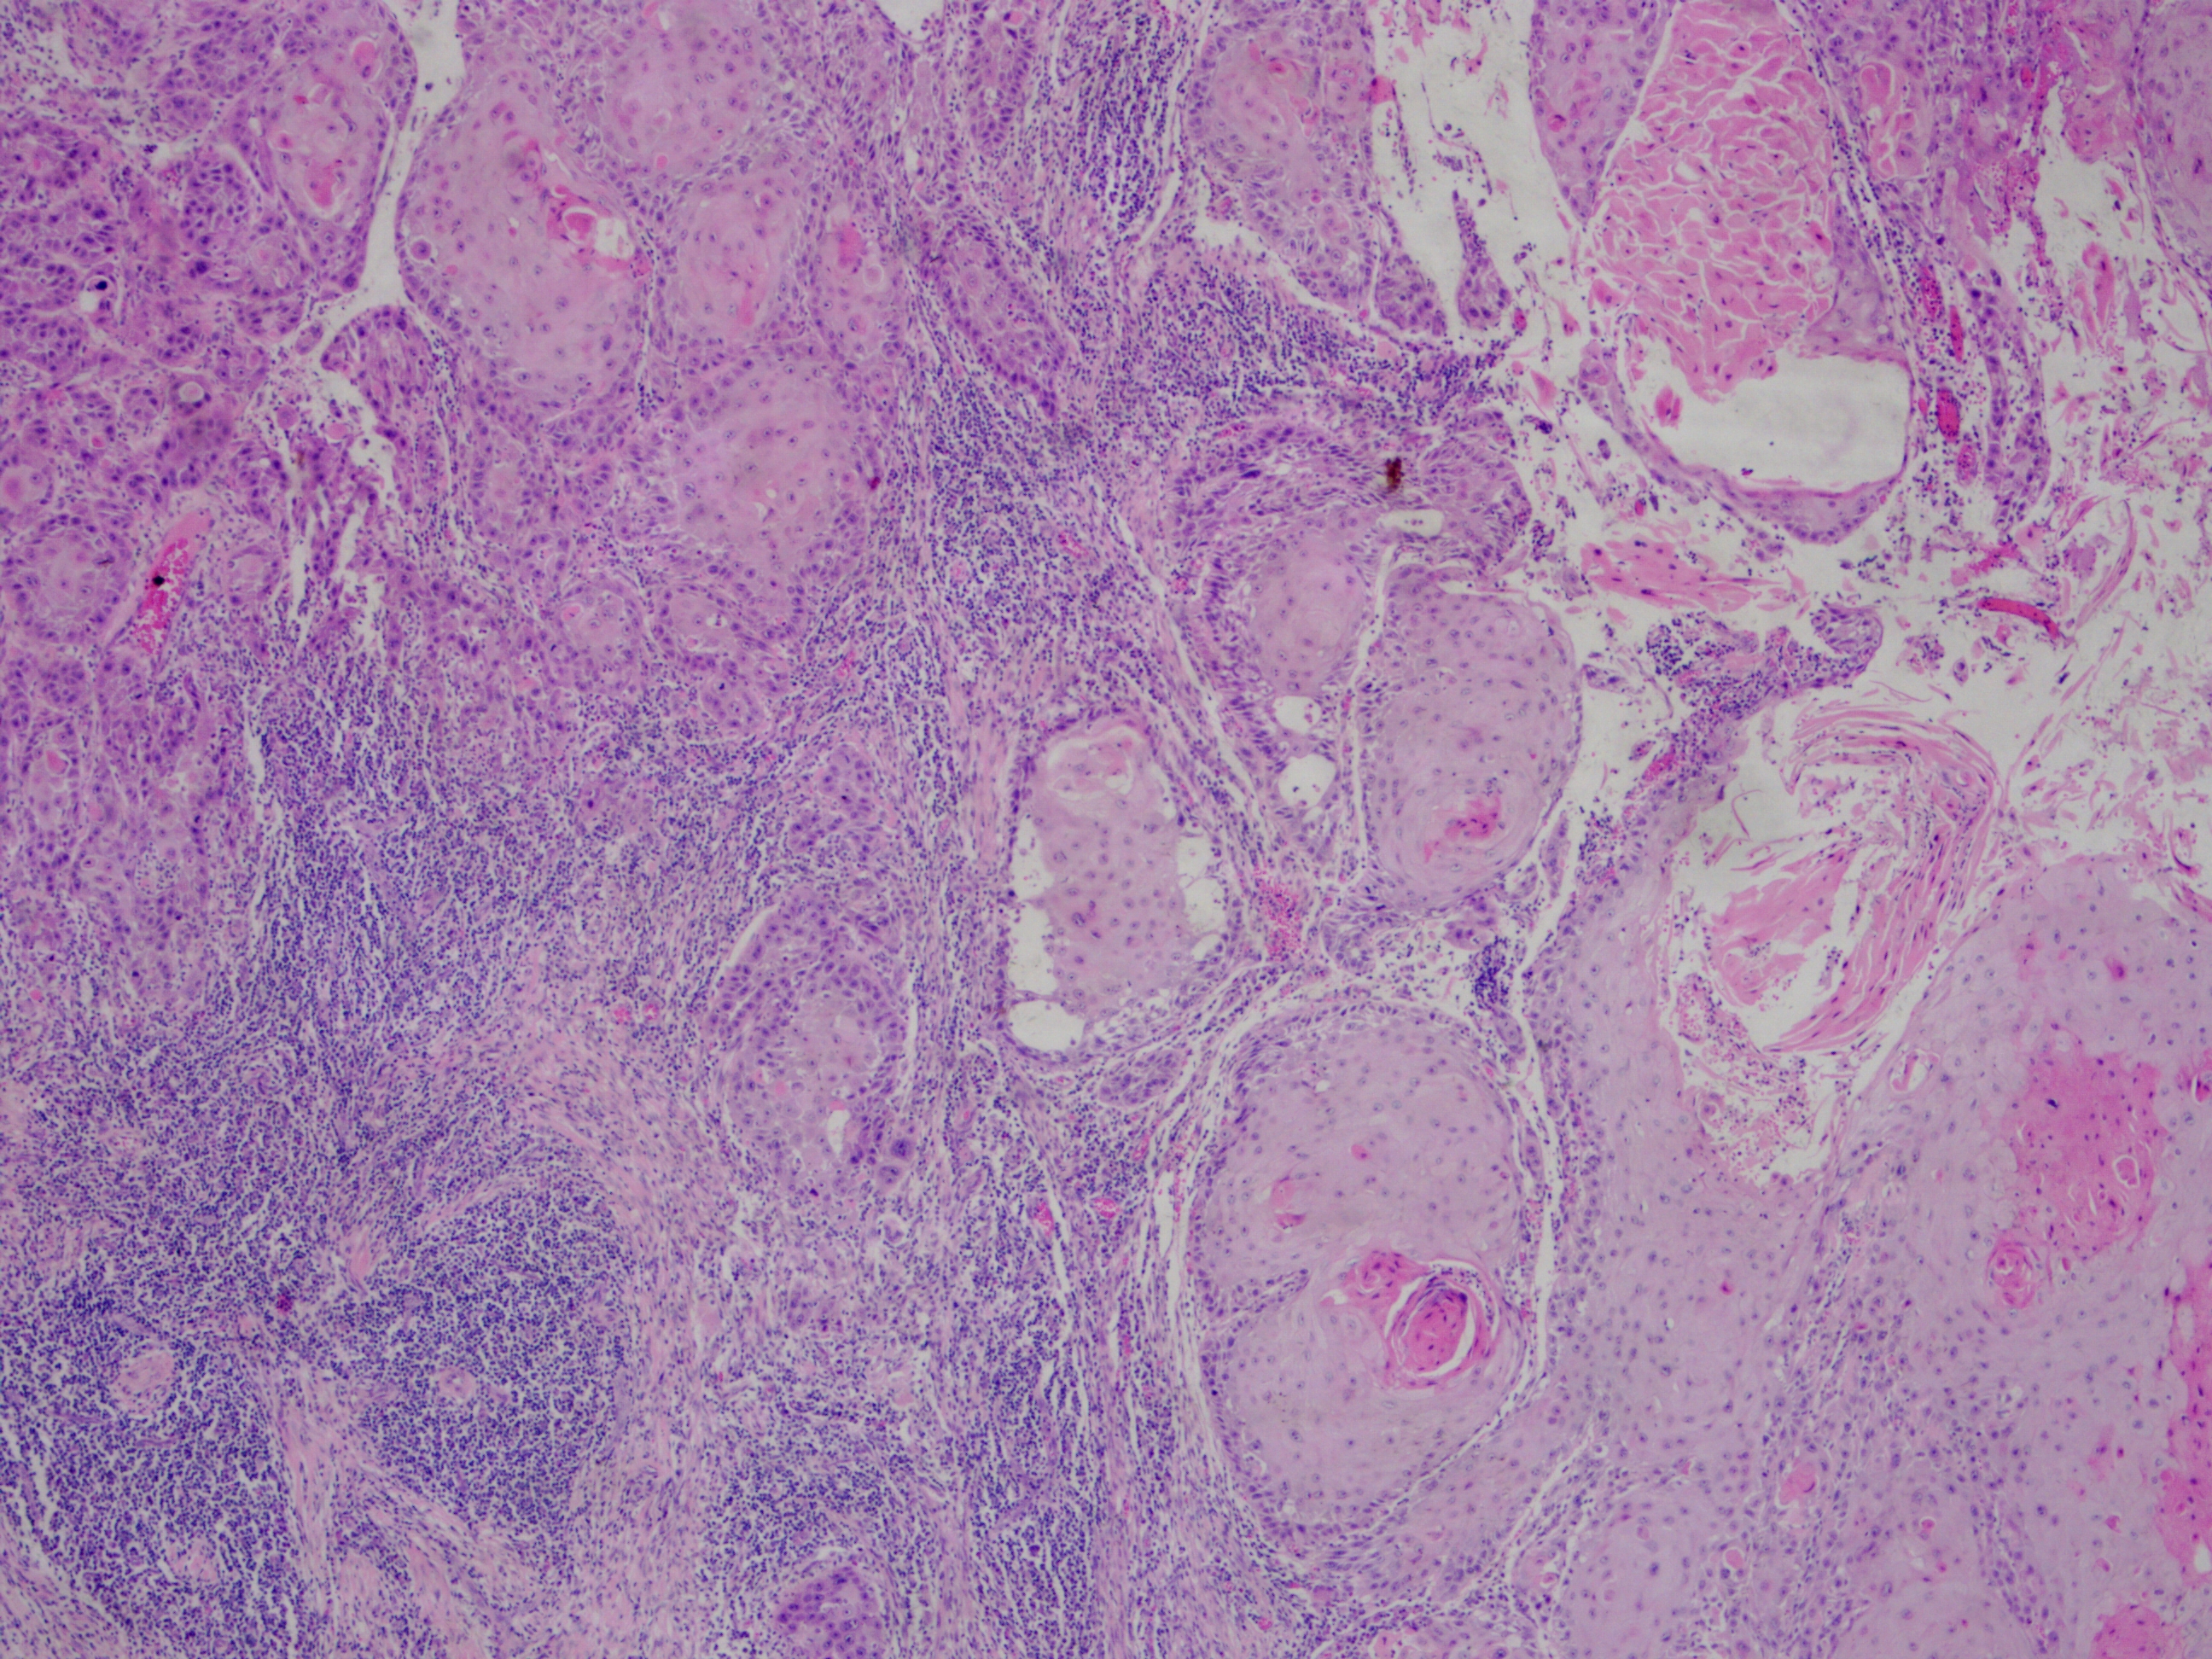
(H&E, original magnification x40)
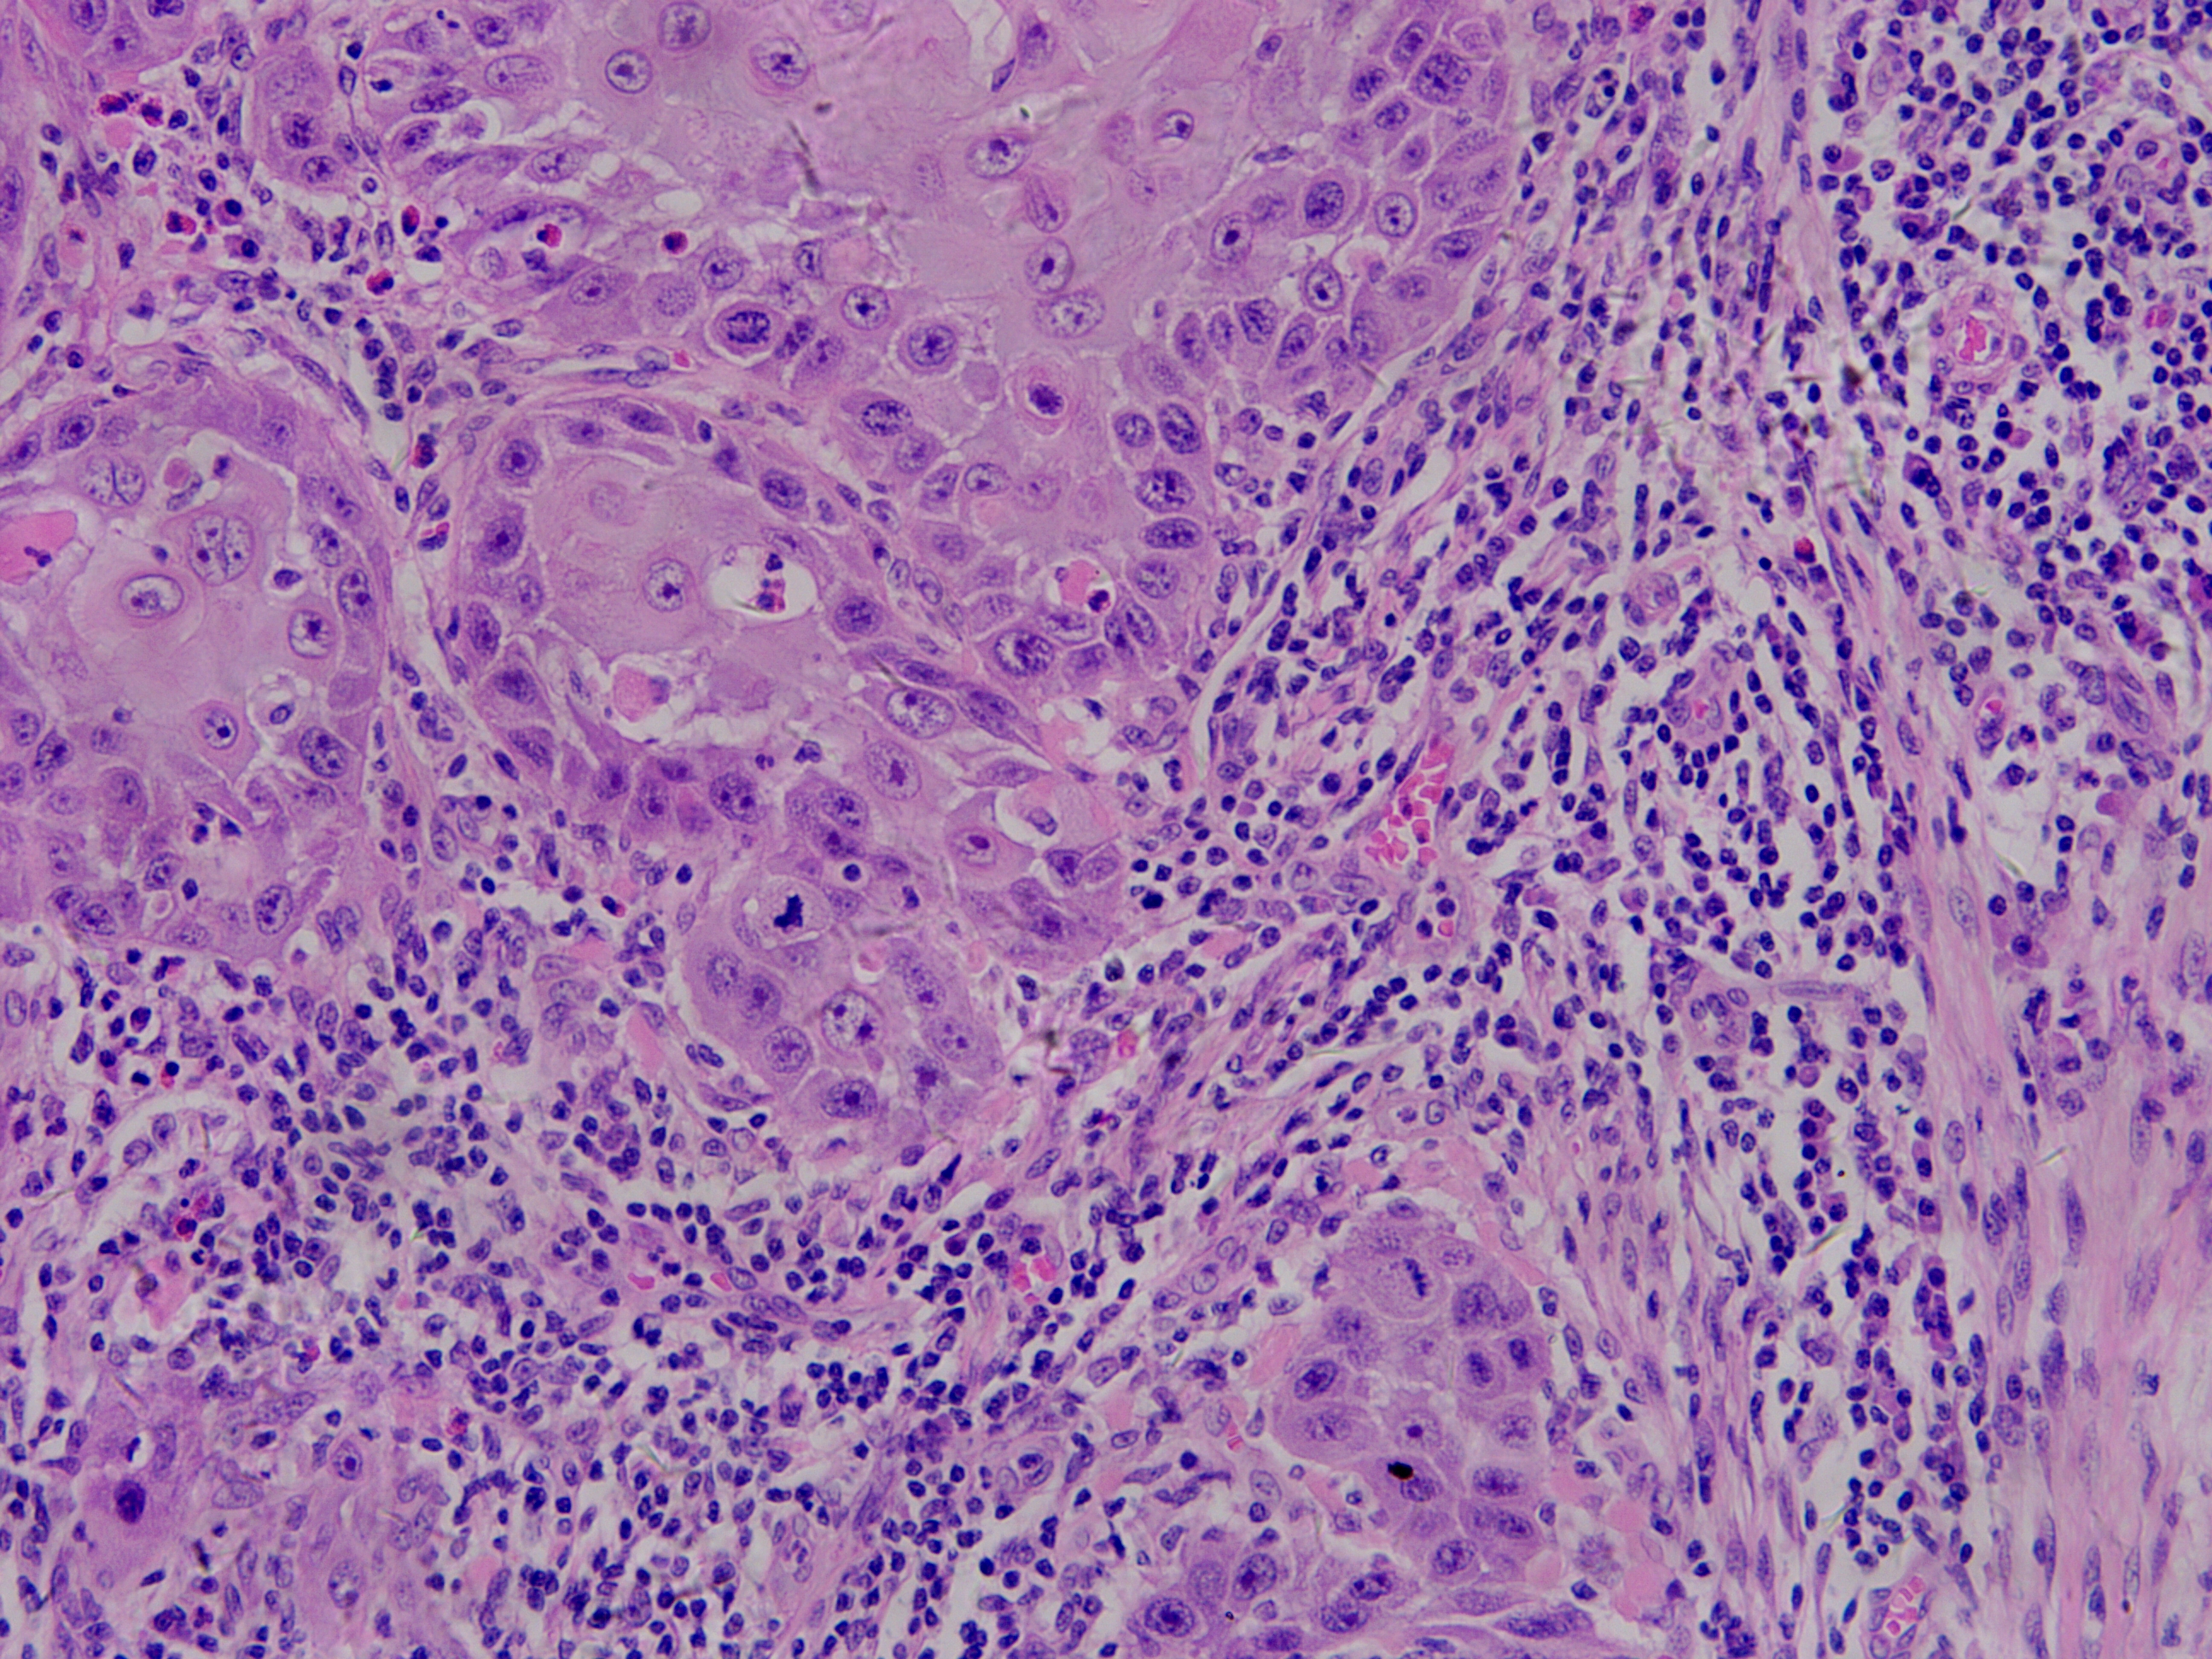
(H&E, original magnification x200)
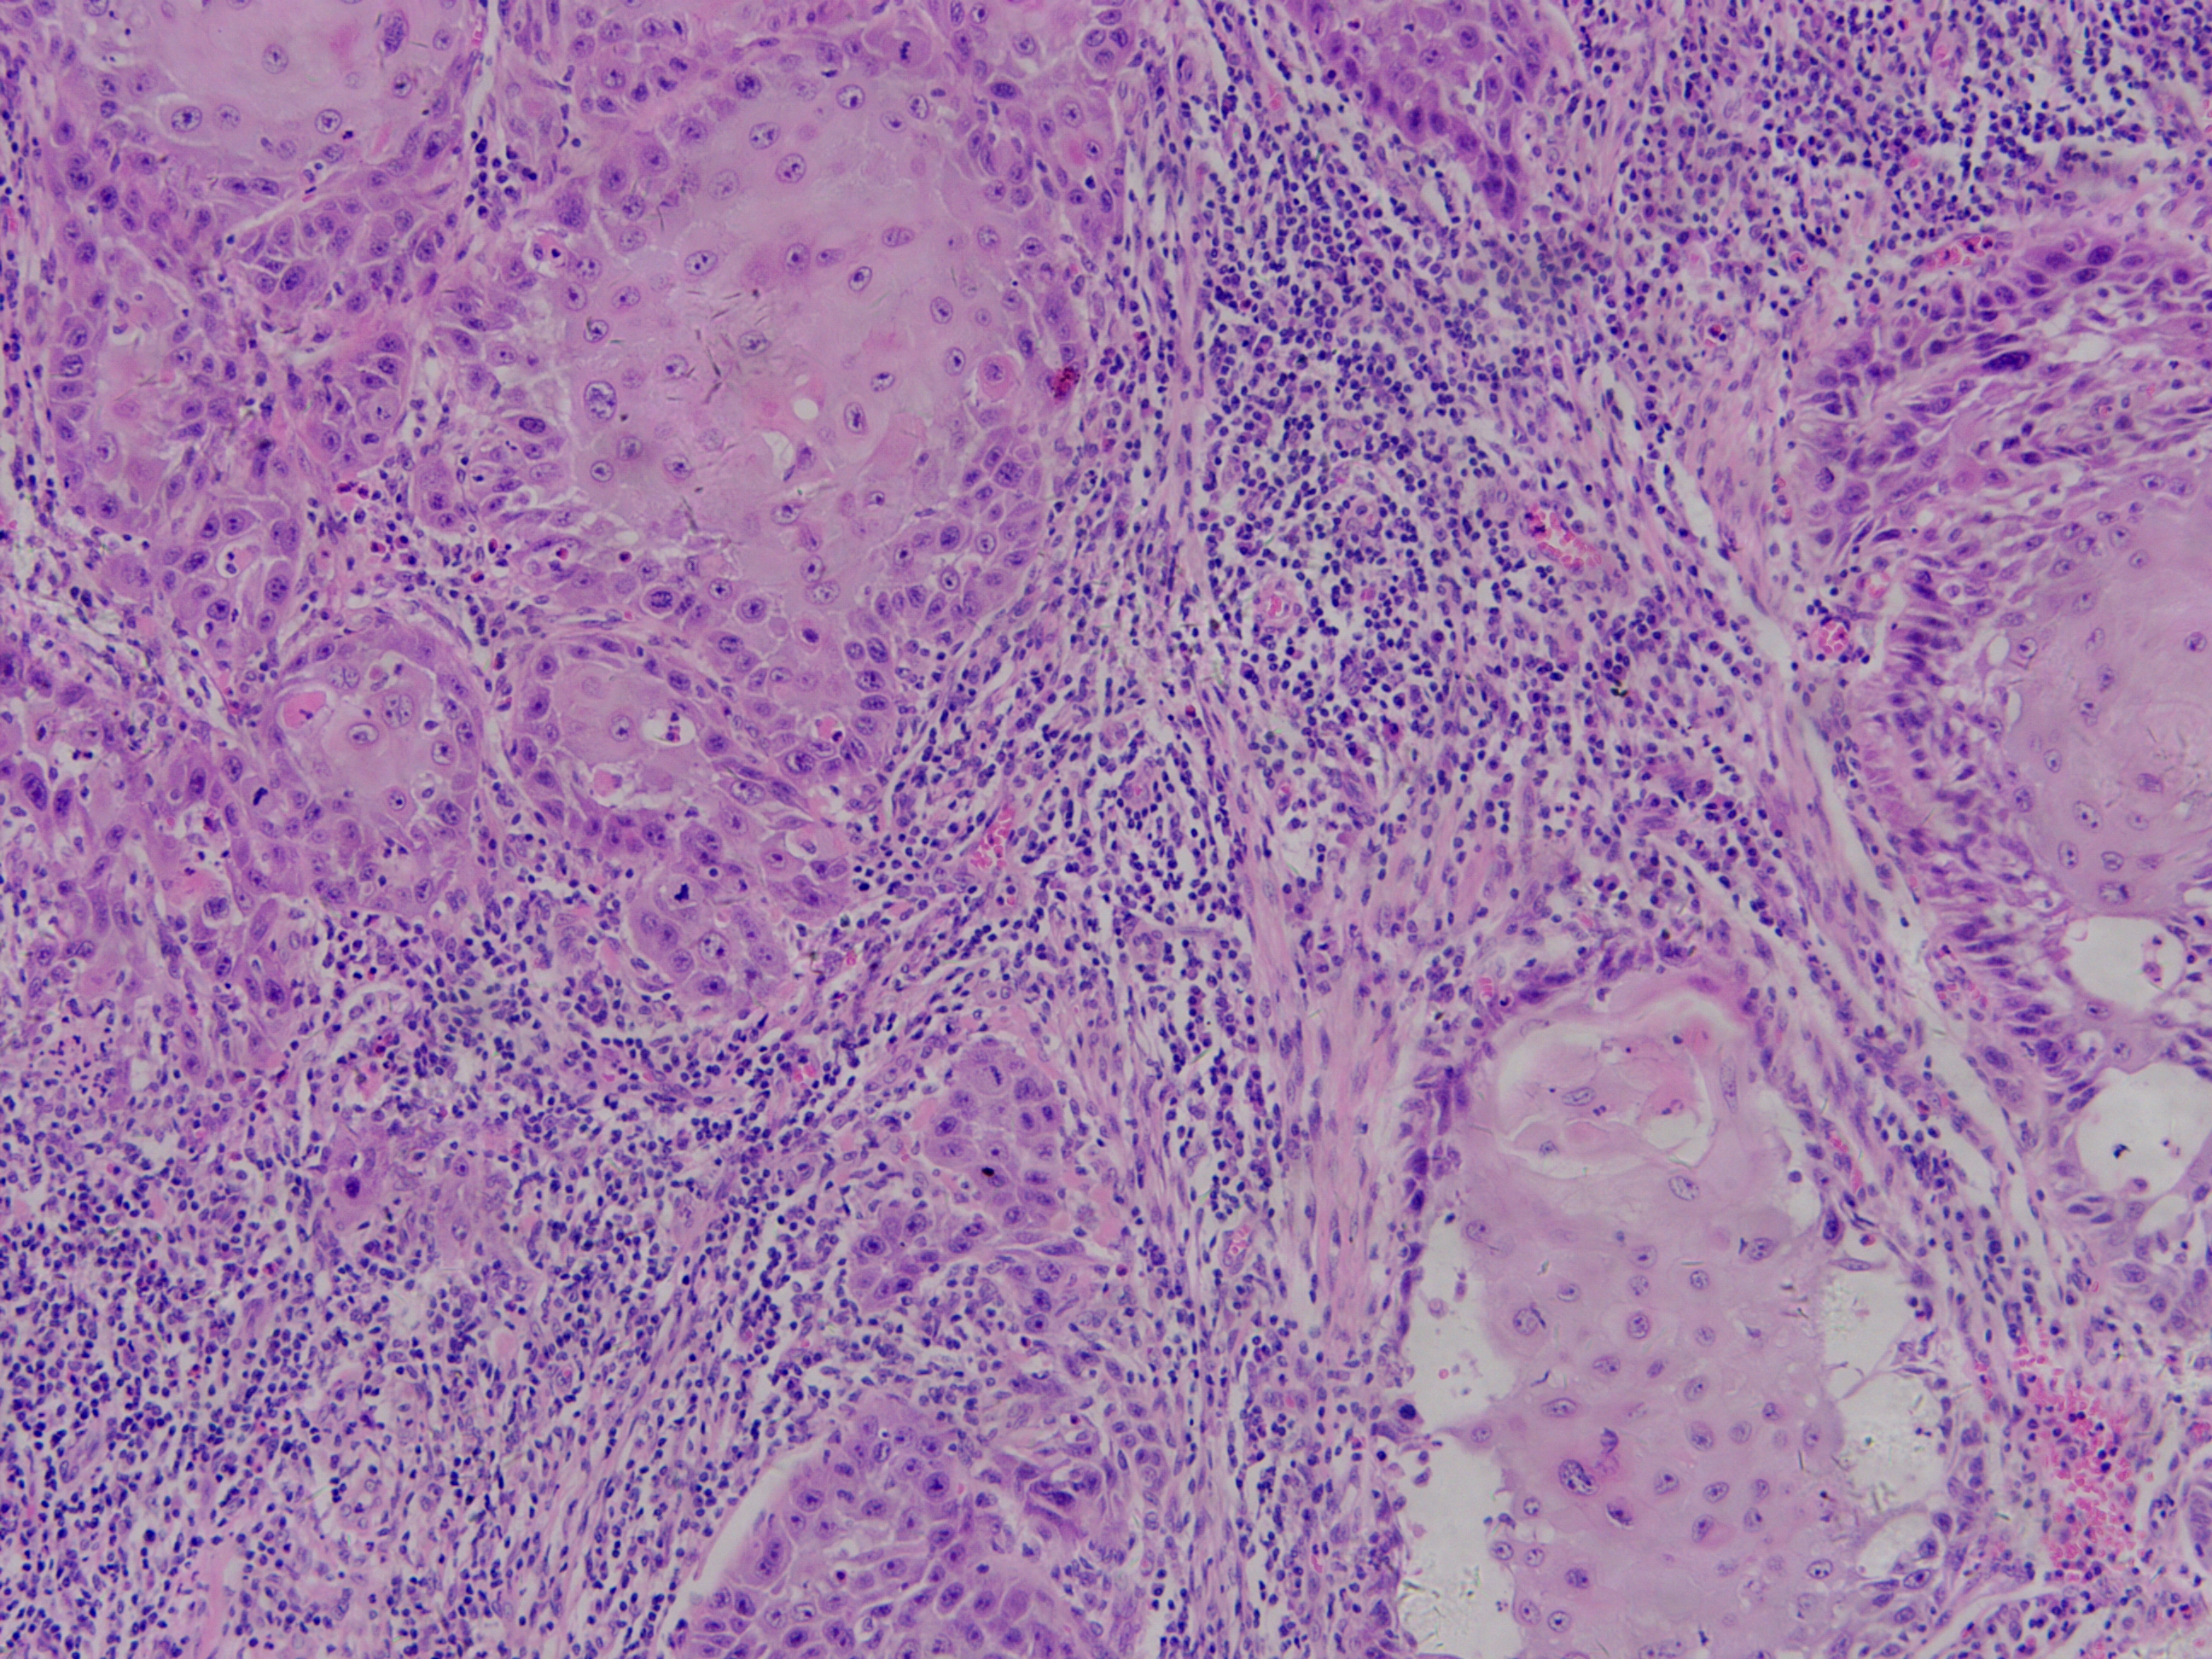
(H&E, original magnification x100)
Light microscopy, hematoxylin and eosin stain, tissue from the gingiva or jaw. In view is the core of the tumor.
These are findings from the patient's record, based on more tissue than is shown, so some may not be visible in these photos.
The tumor was diagnosed as well differentiated squamous cell carcinoma (G1). The record does not list vascular invasion, perineural invasion (PNI) or regional lymph node metastasis. The record gives the resection margin as negative.